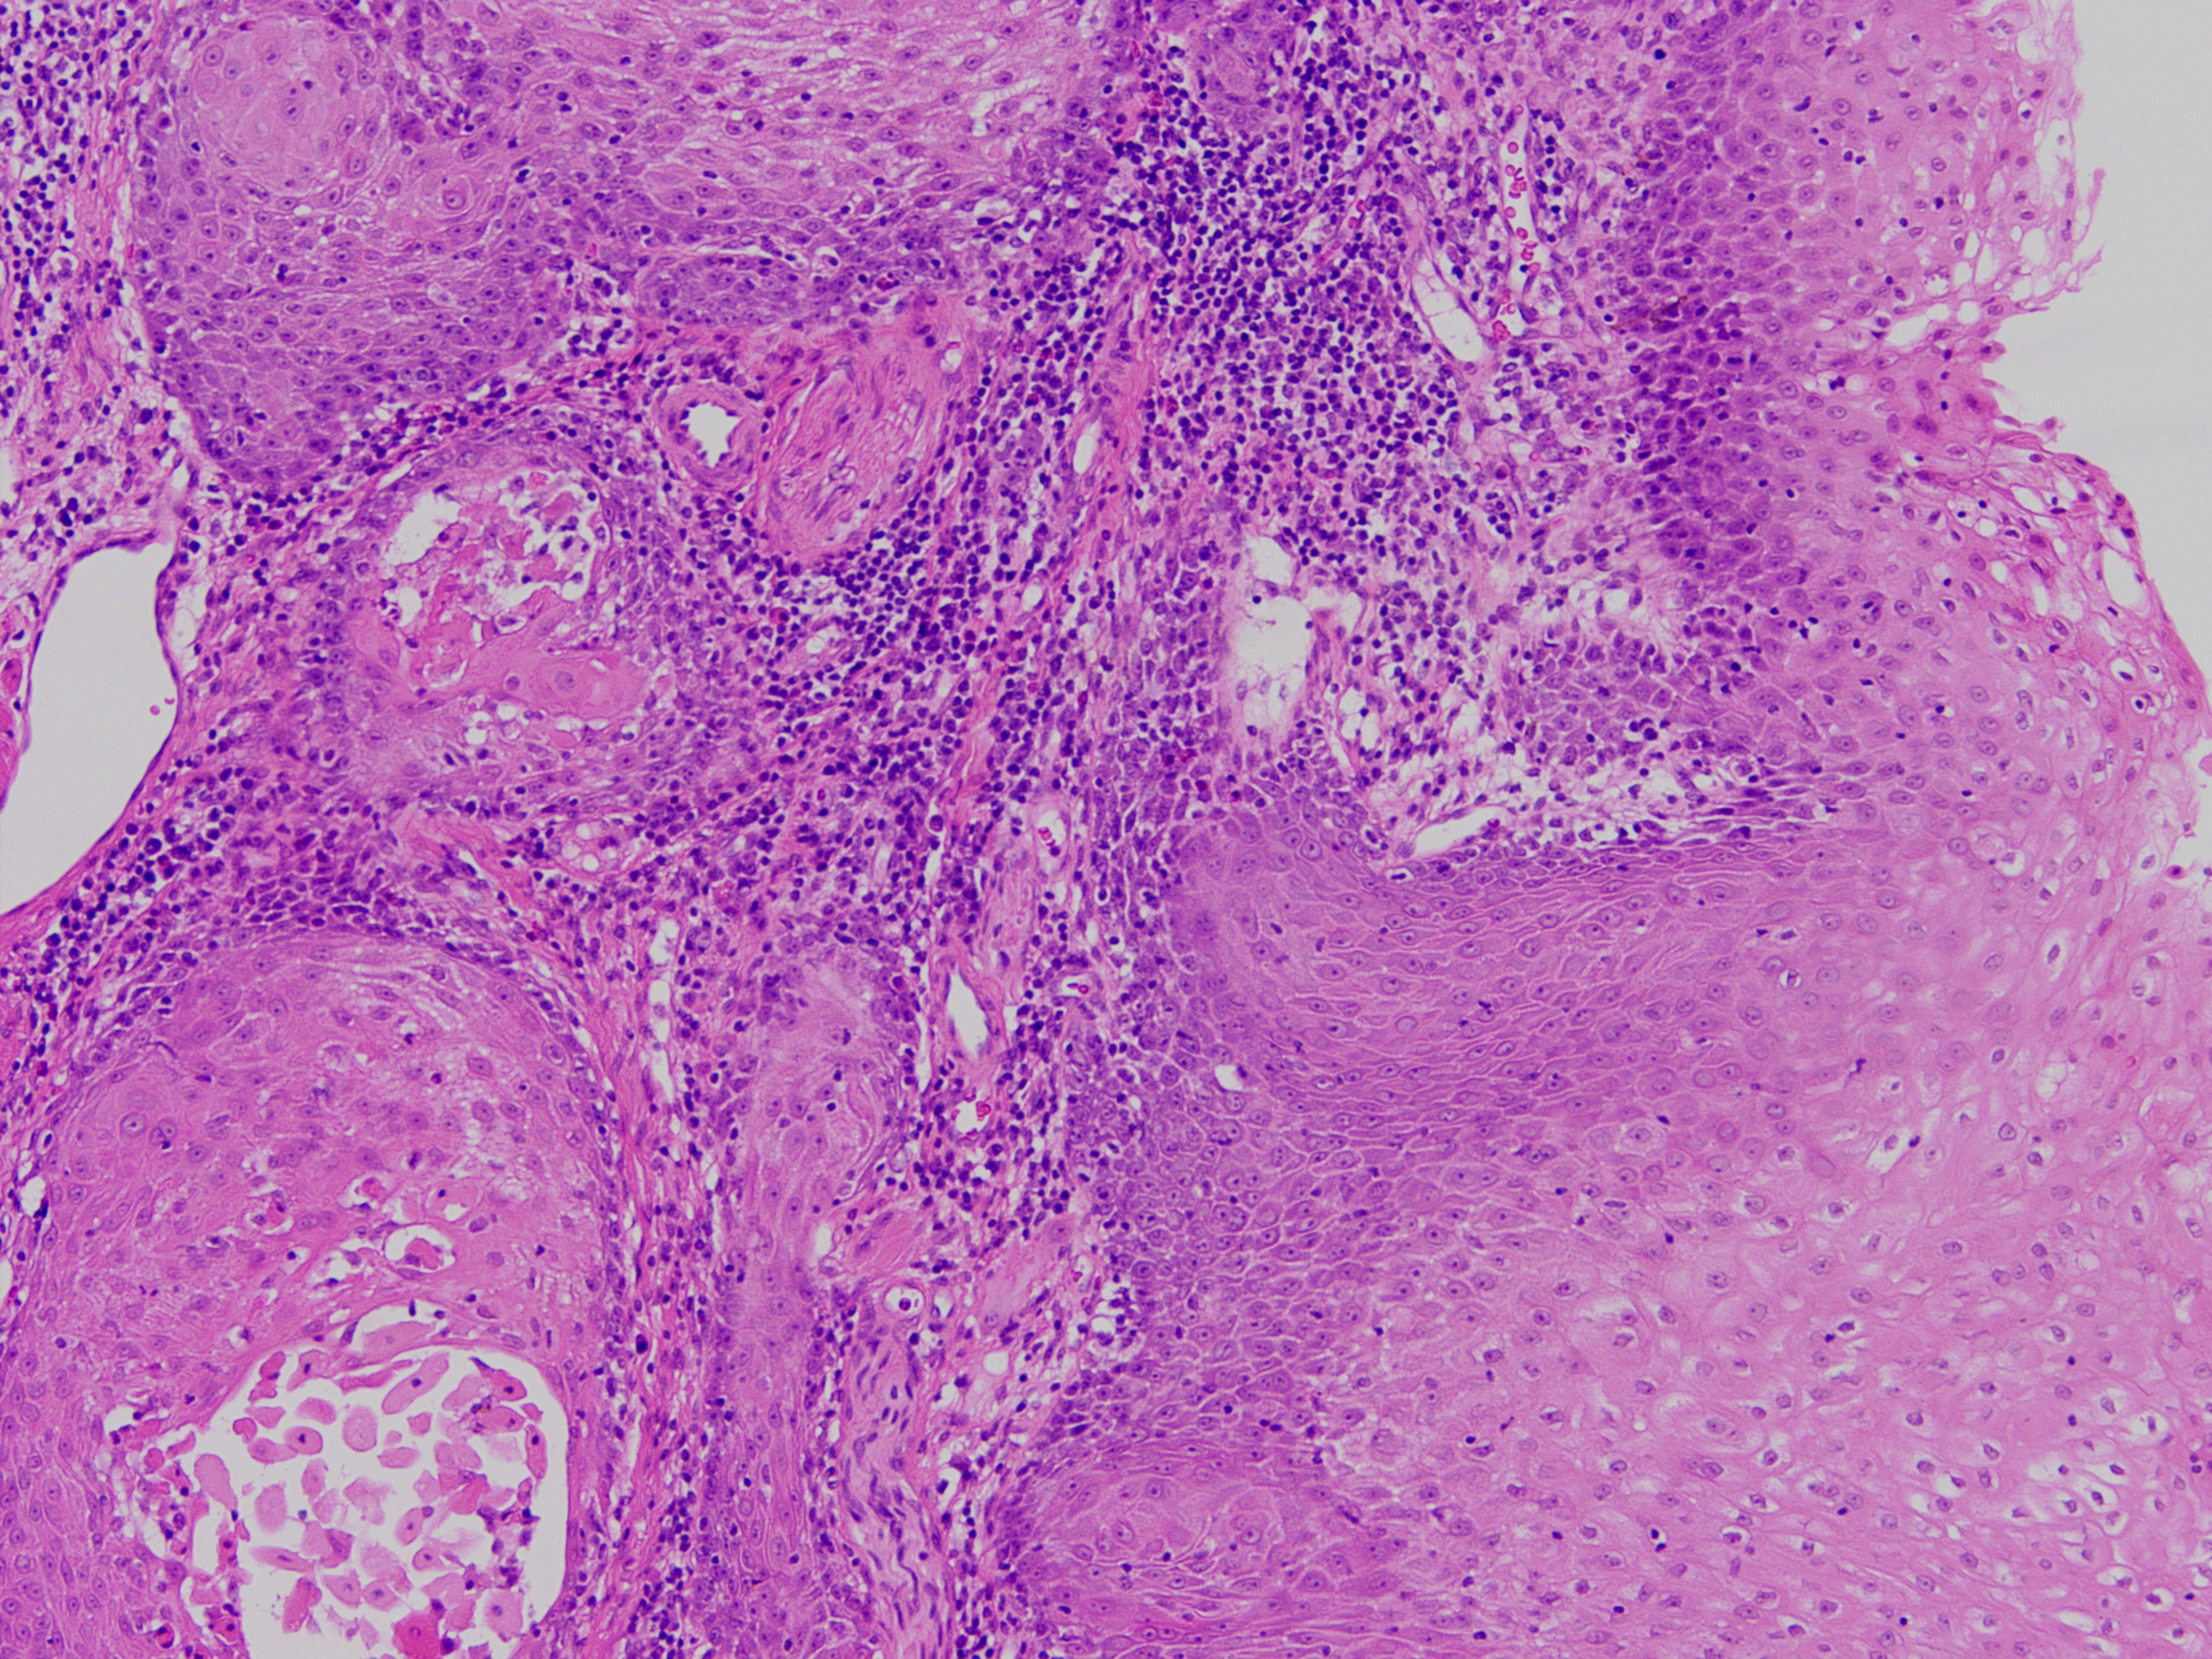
View 1: total magnification 100×.
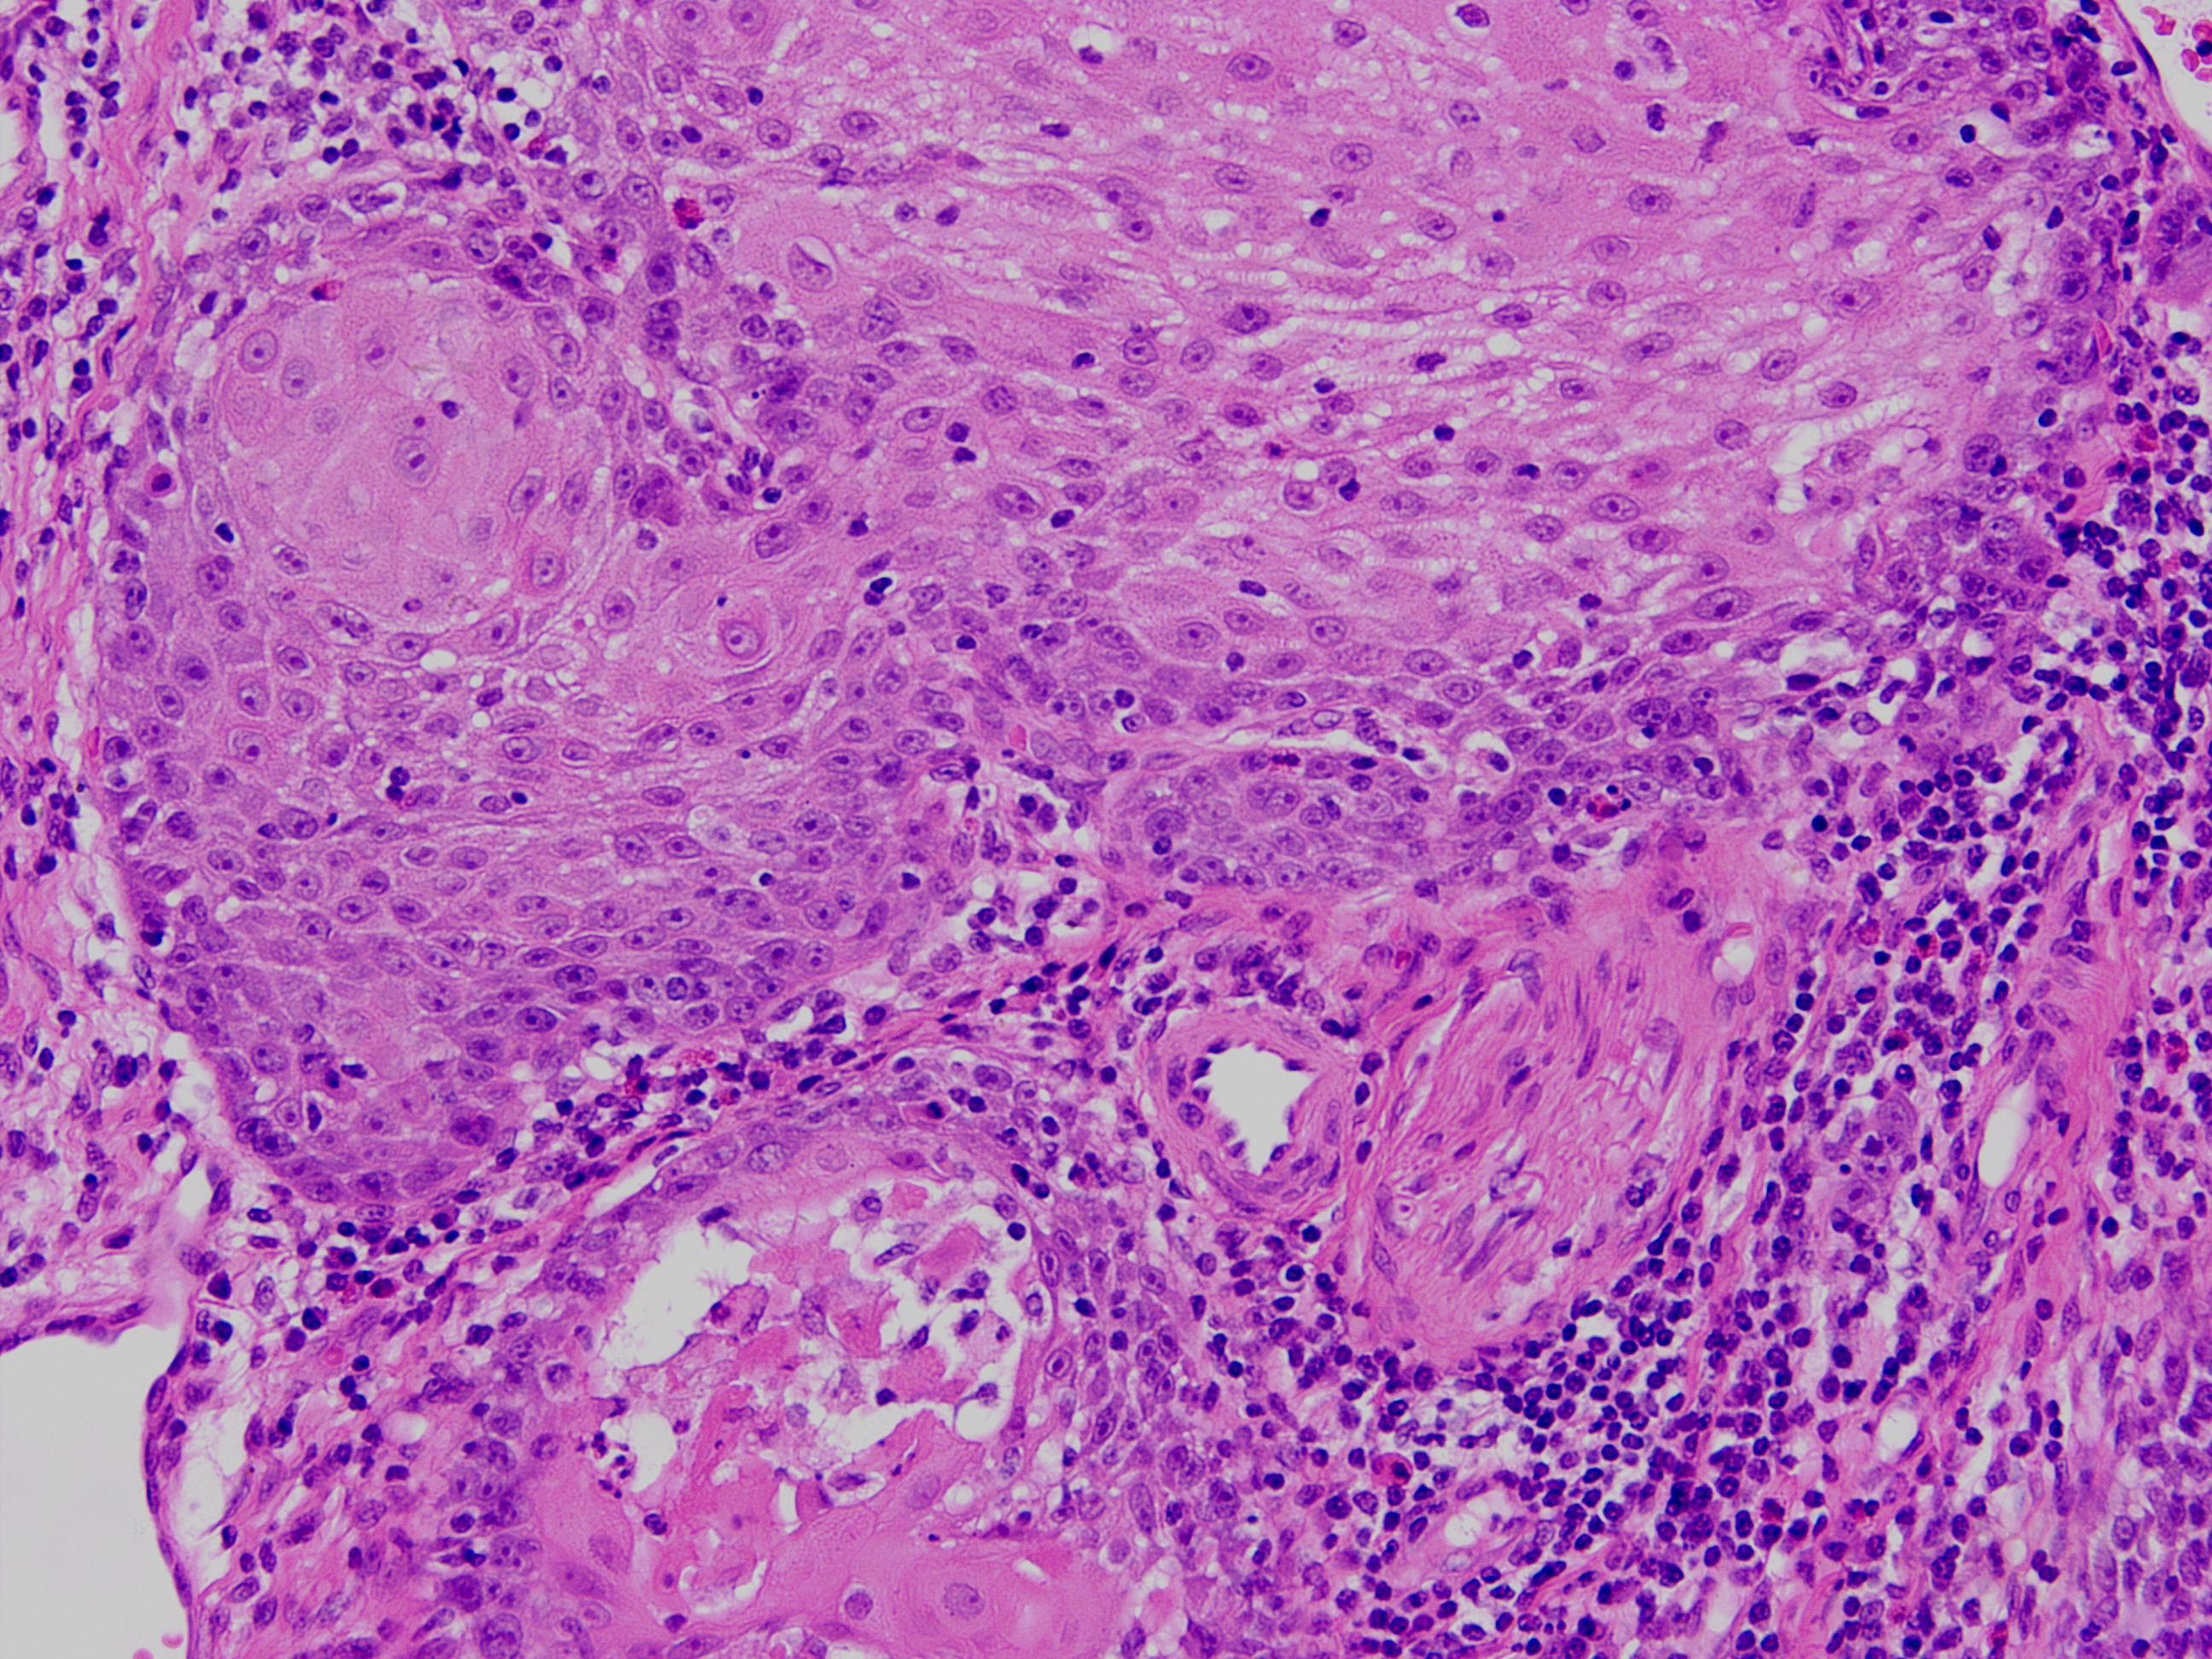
View 2: total magnification 200×.
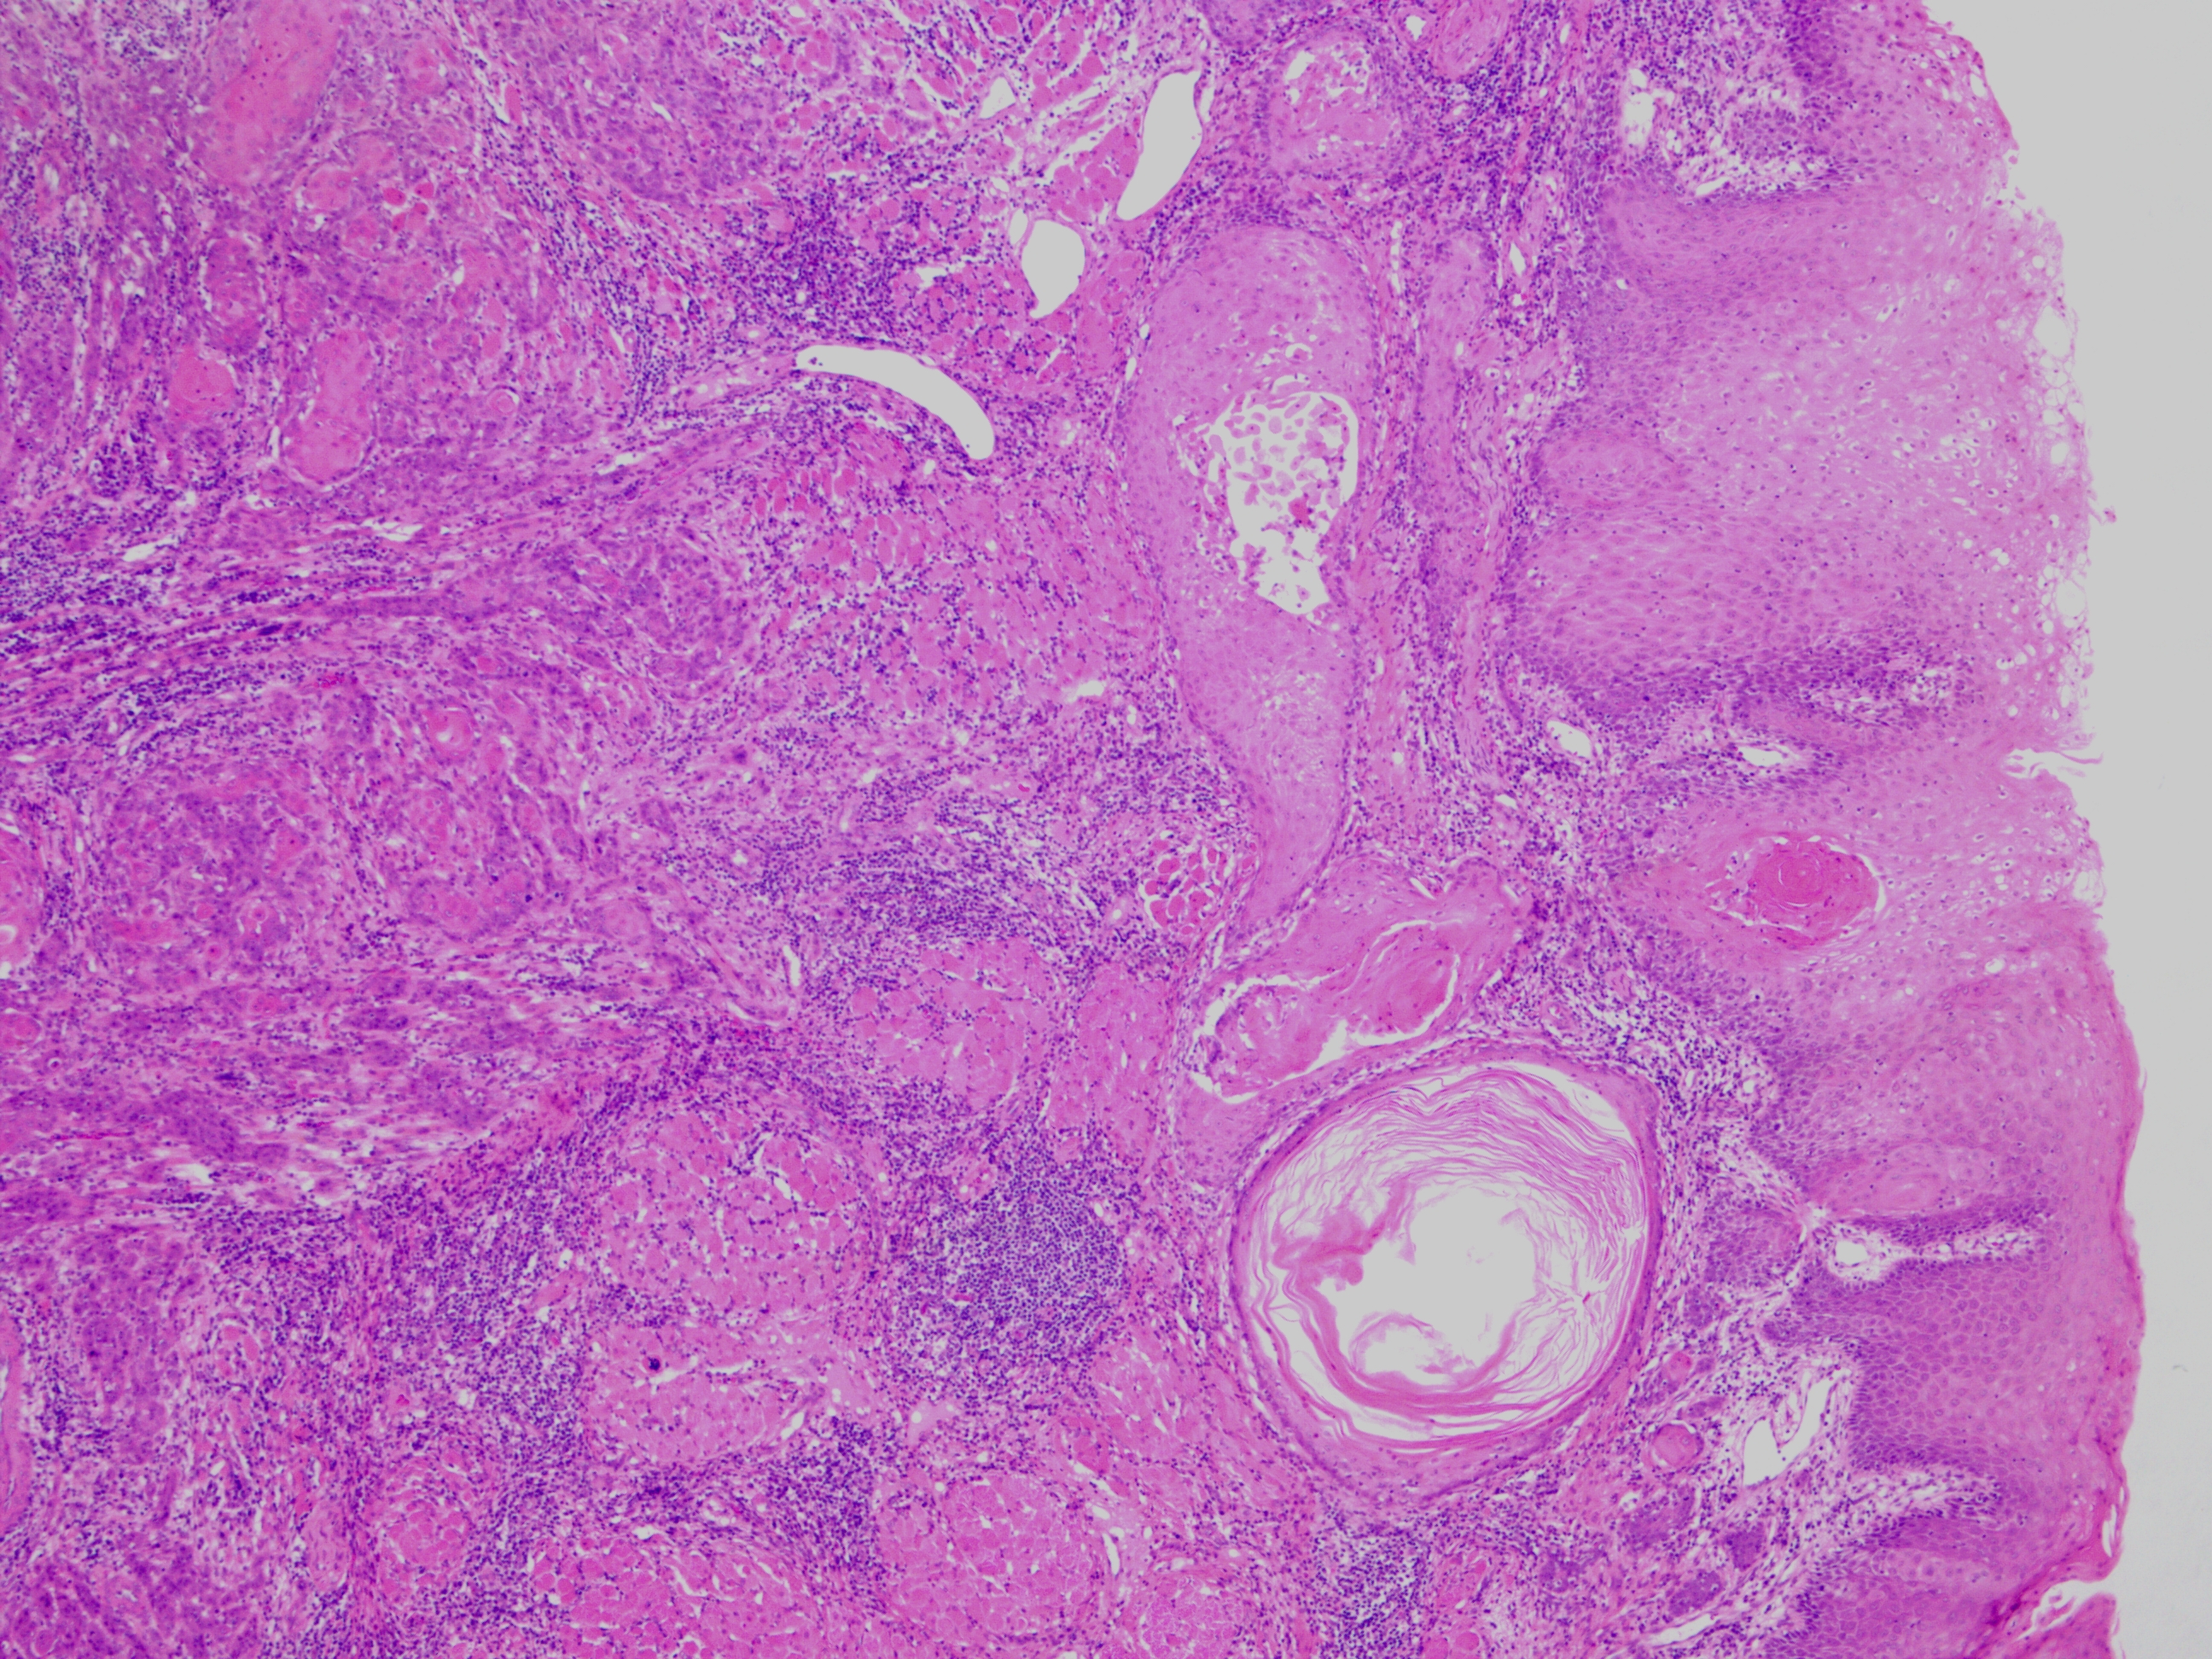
View 3: total magnification 40×.
Histology of a lesion of the tongue (H&E). The pathologist photographed the tumor.
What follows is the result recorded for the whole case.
The tumor was diagnosed as squamous cell carcinoma (SCC), well differentiated.